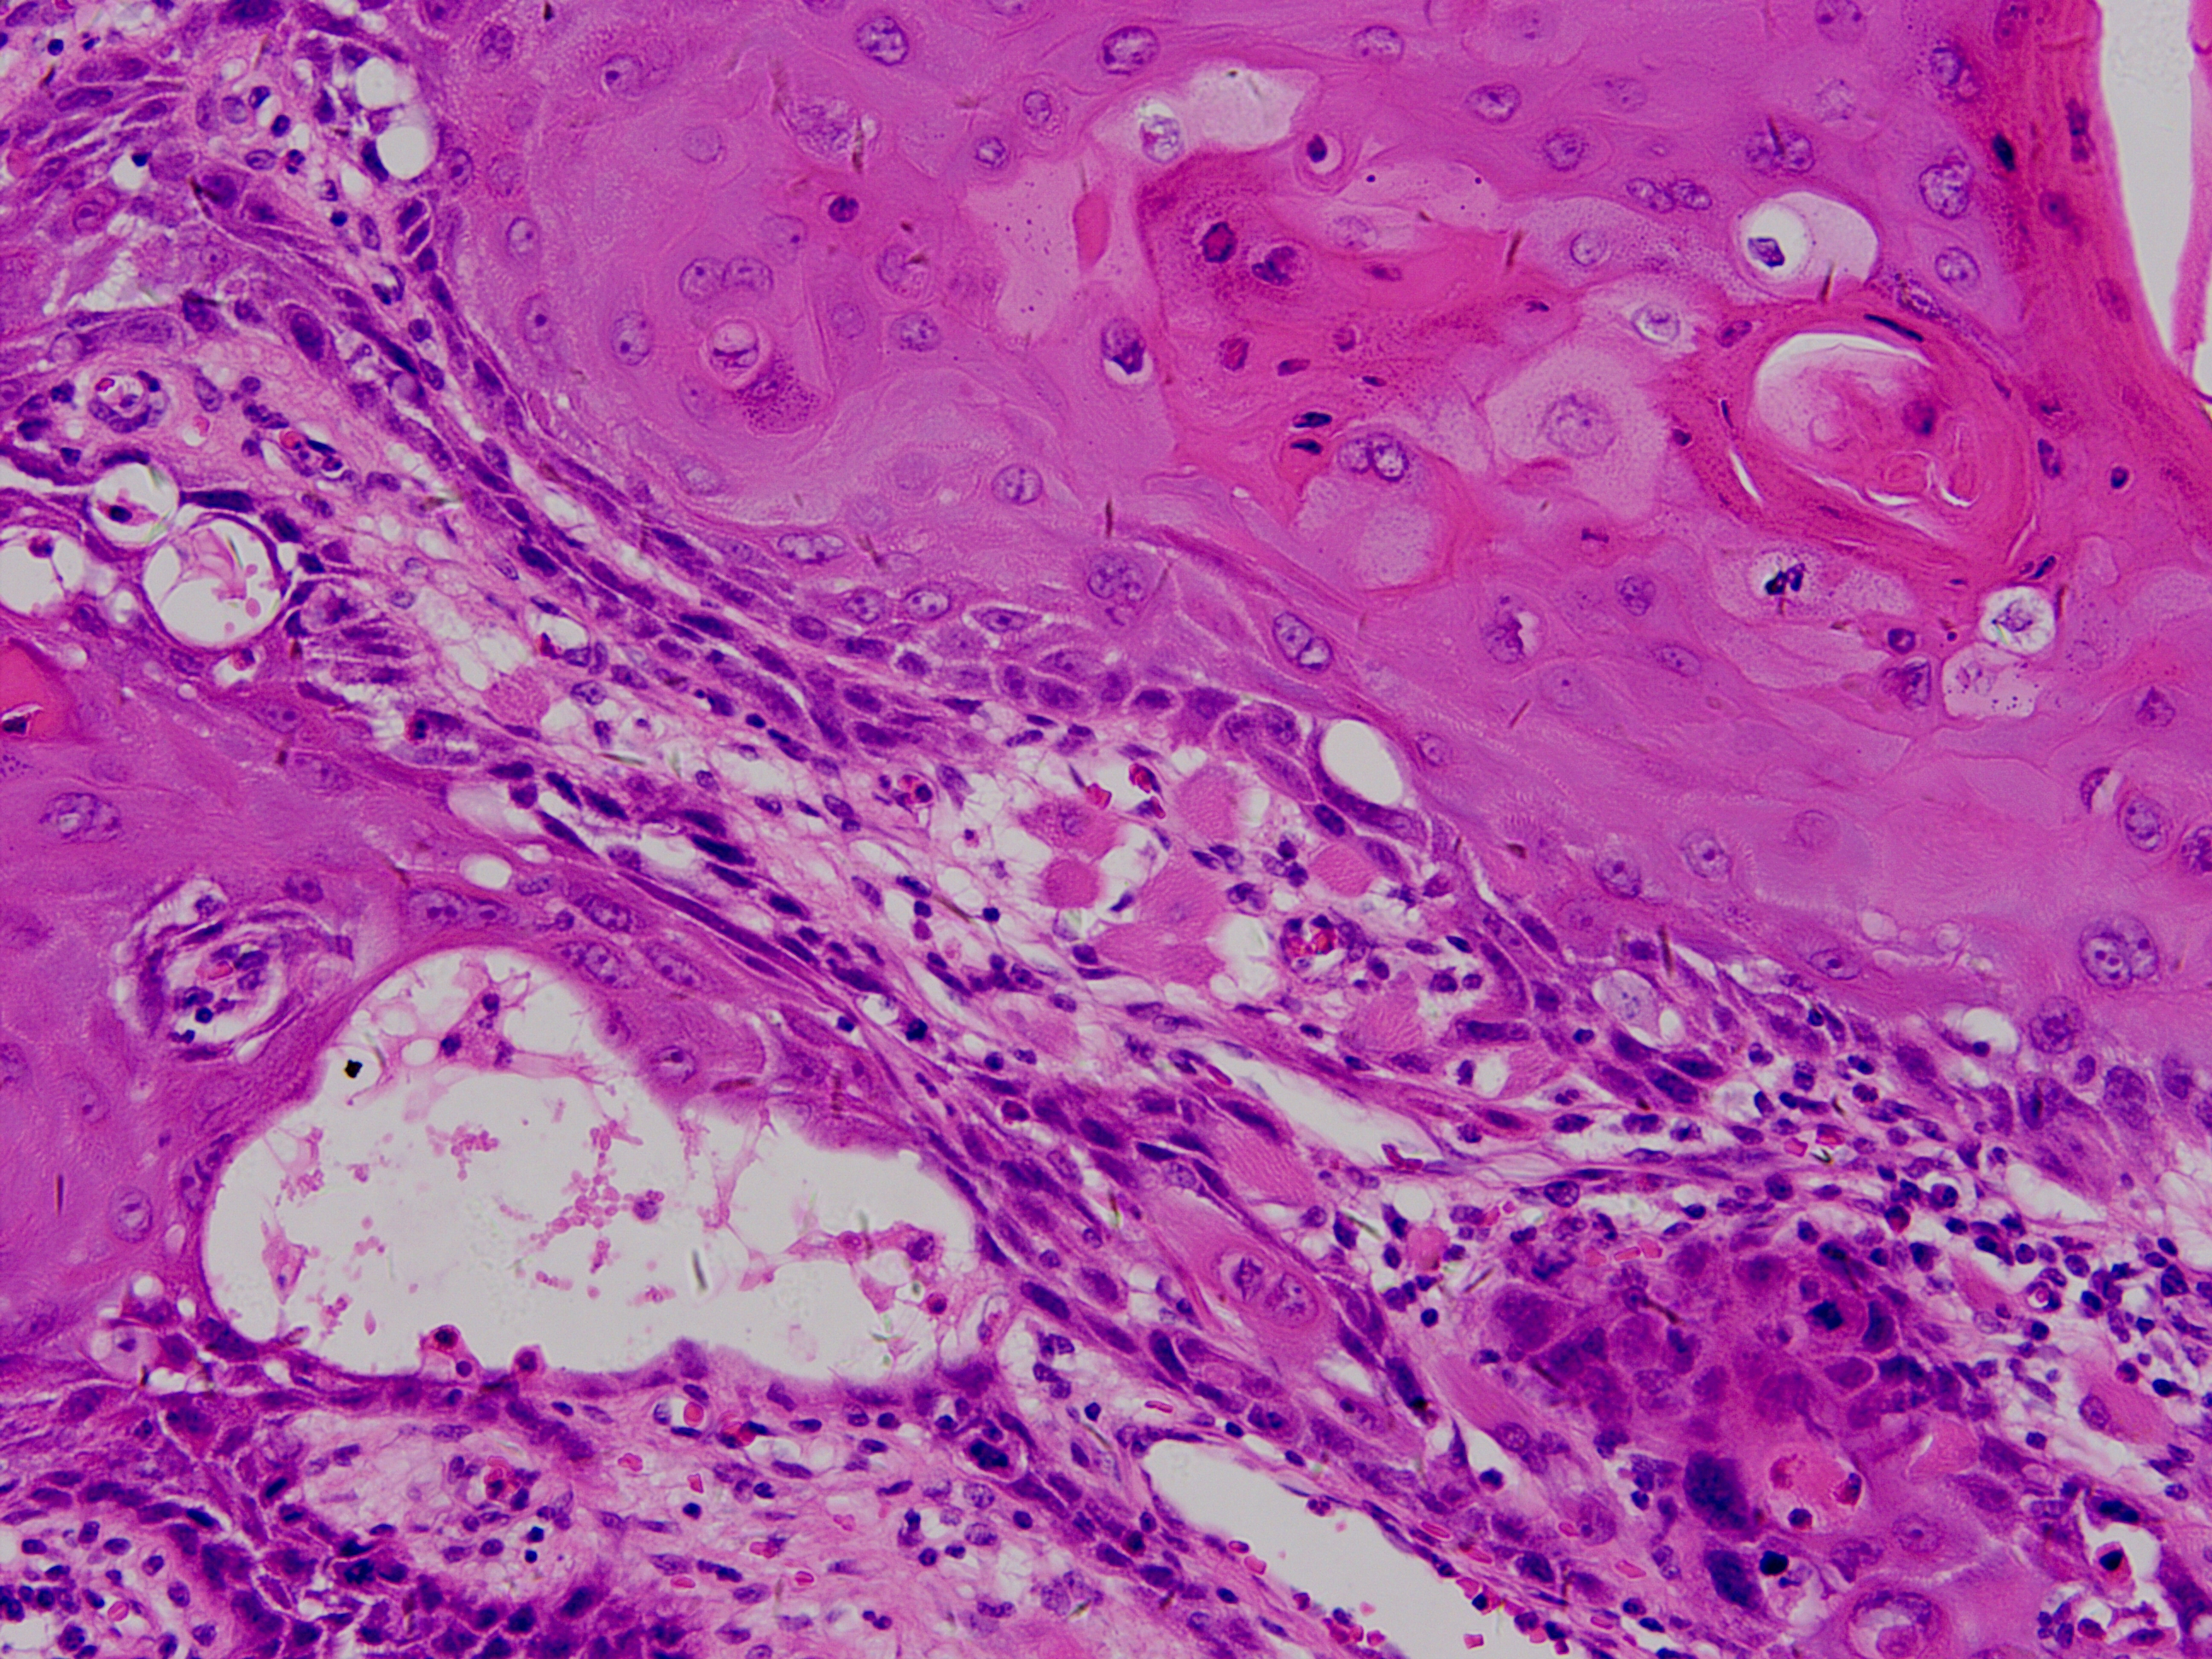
(H&E, ×200)
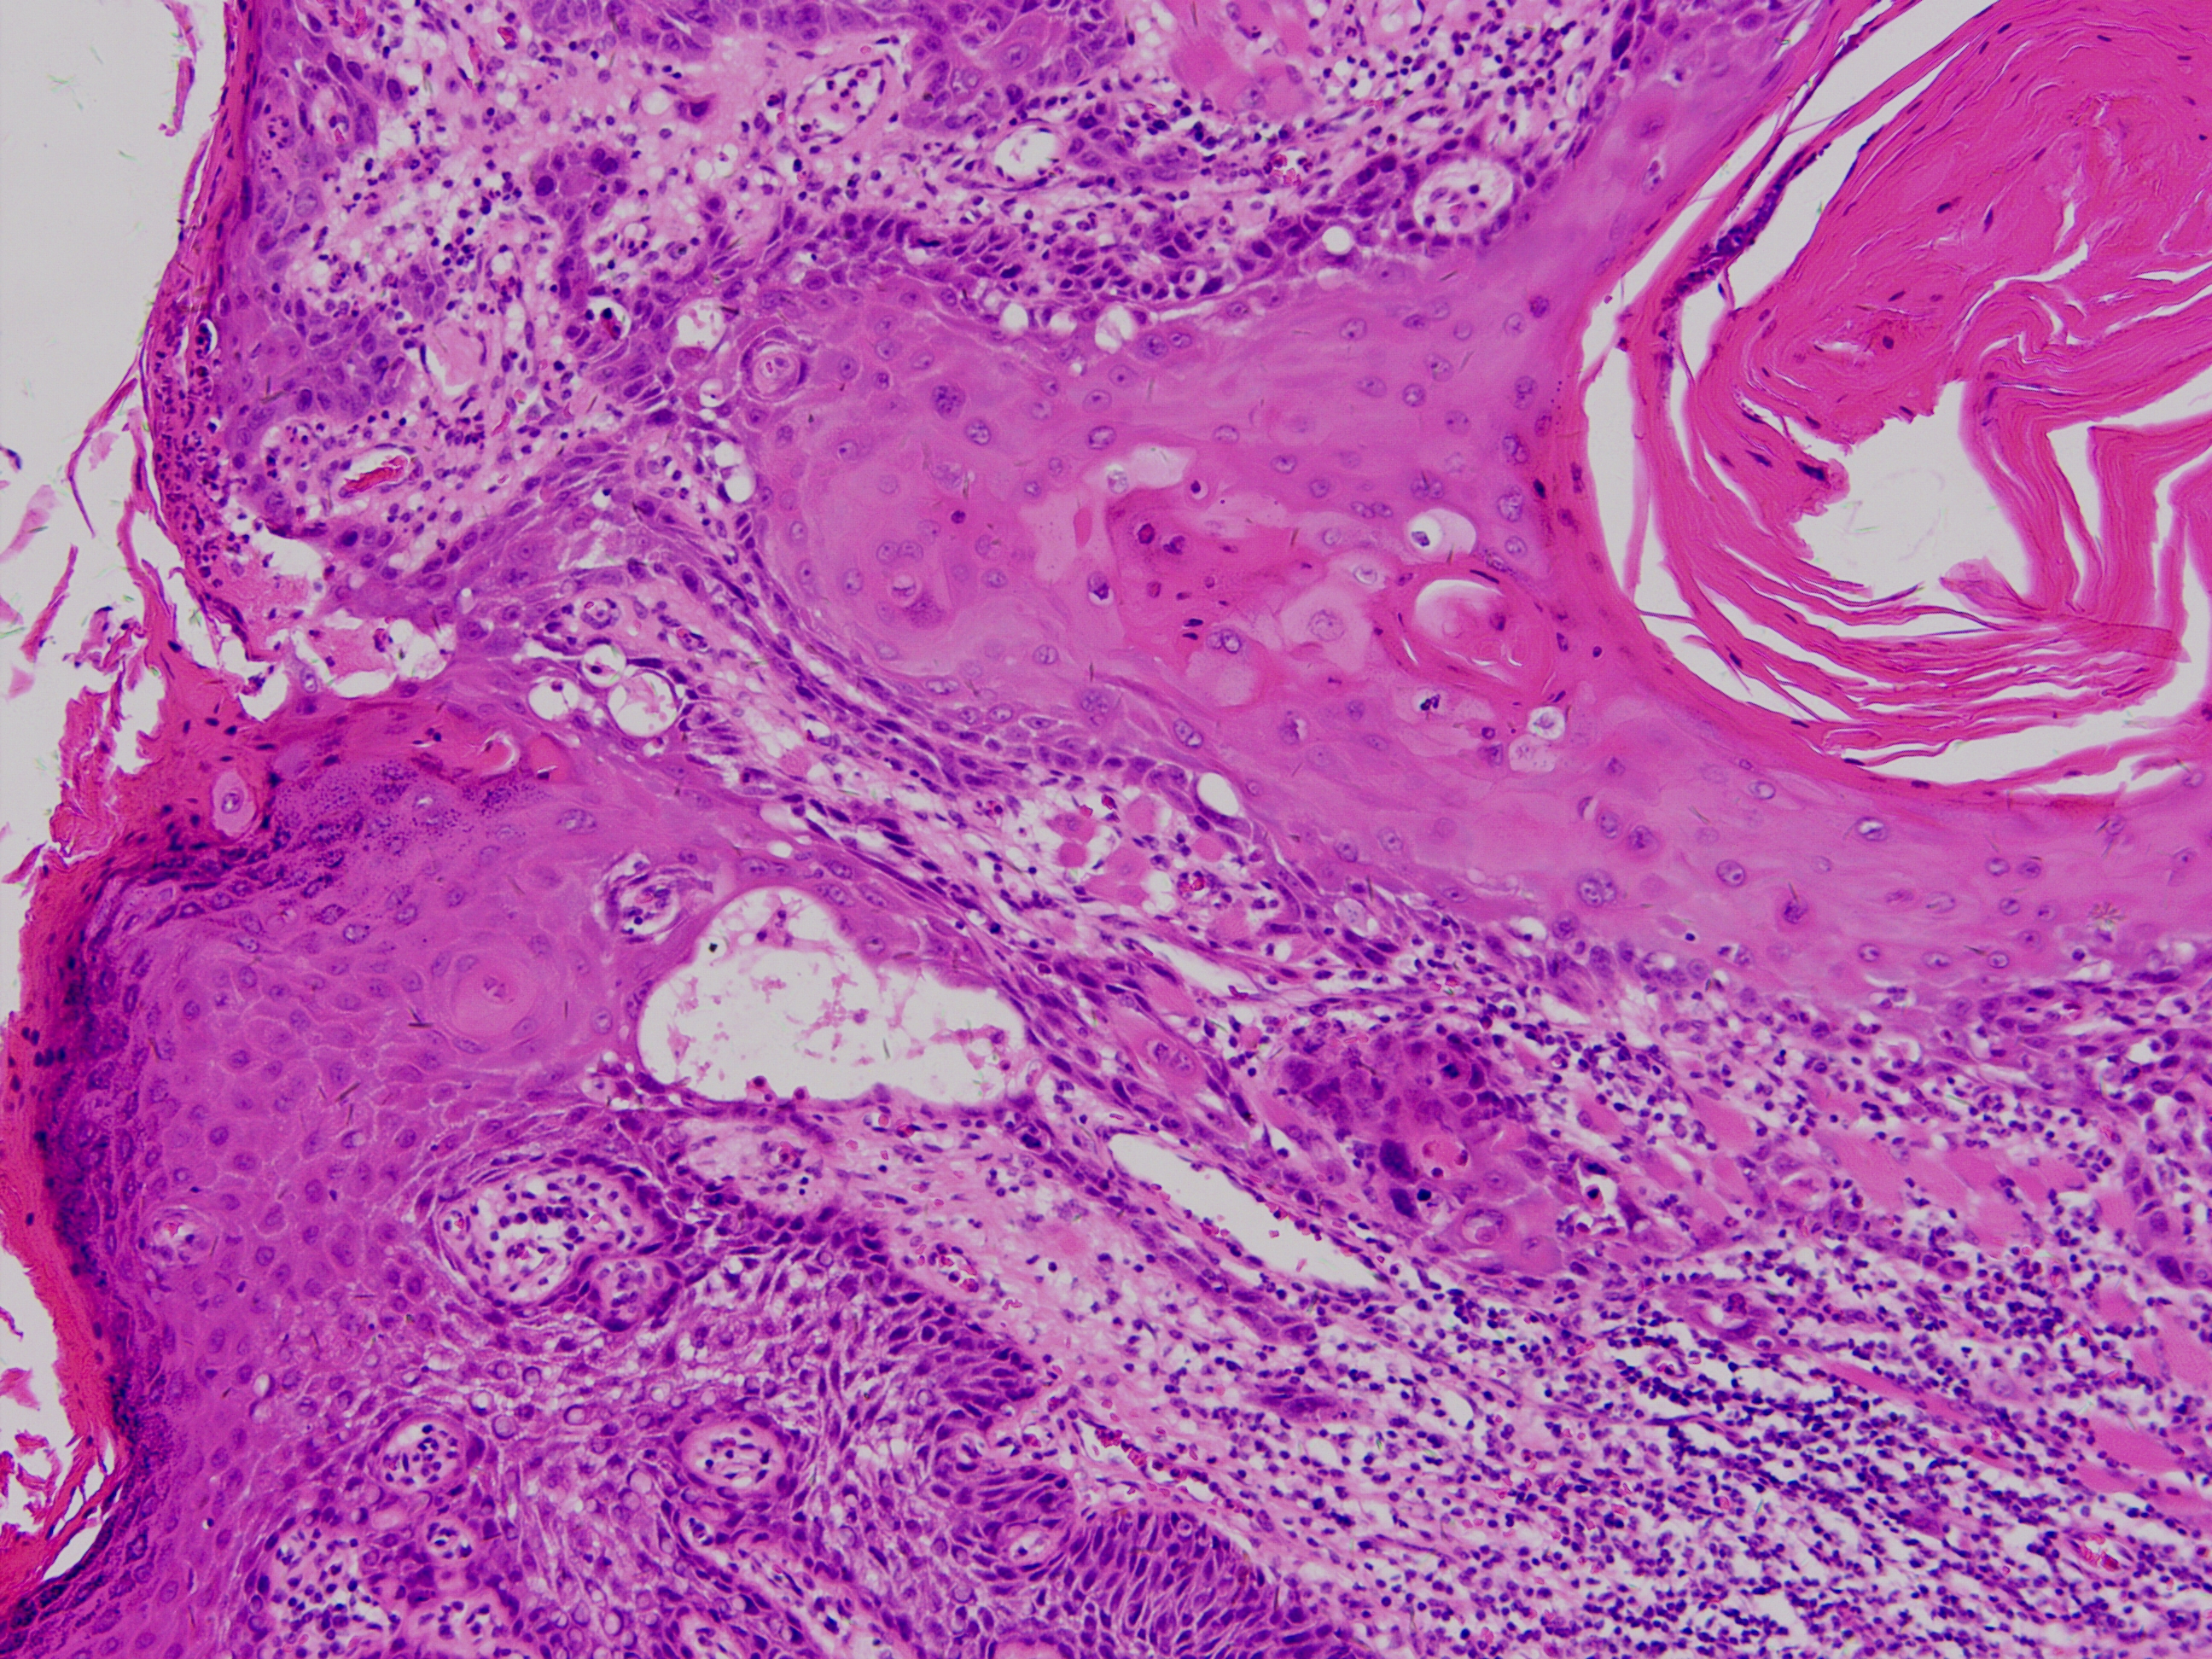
(H&E, ×100)
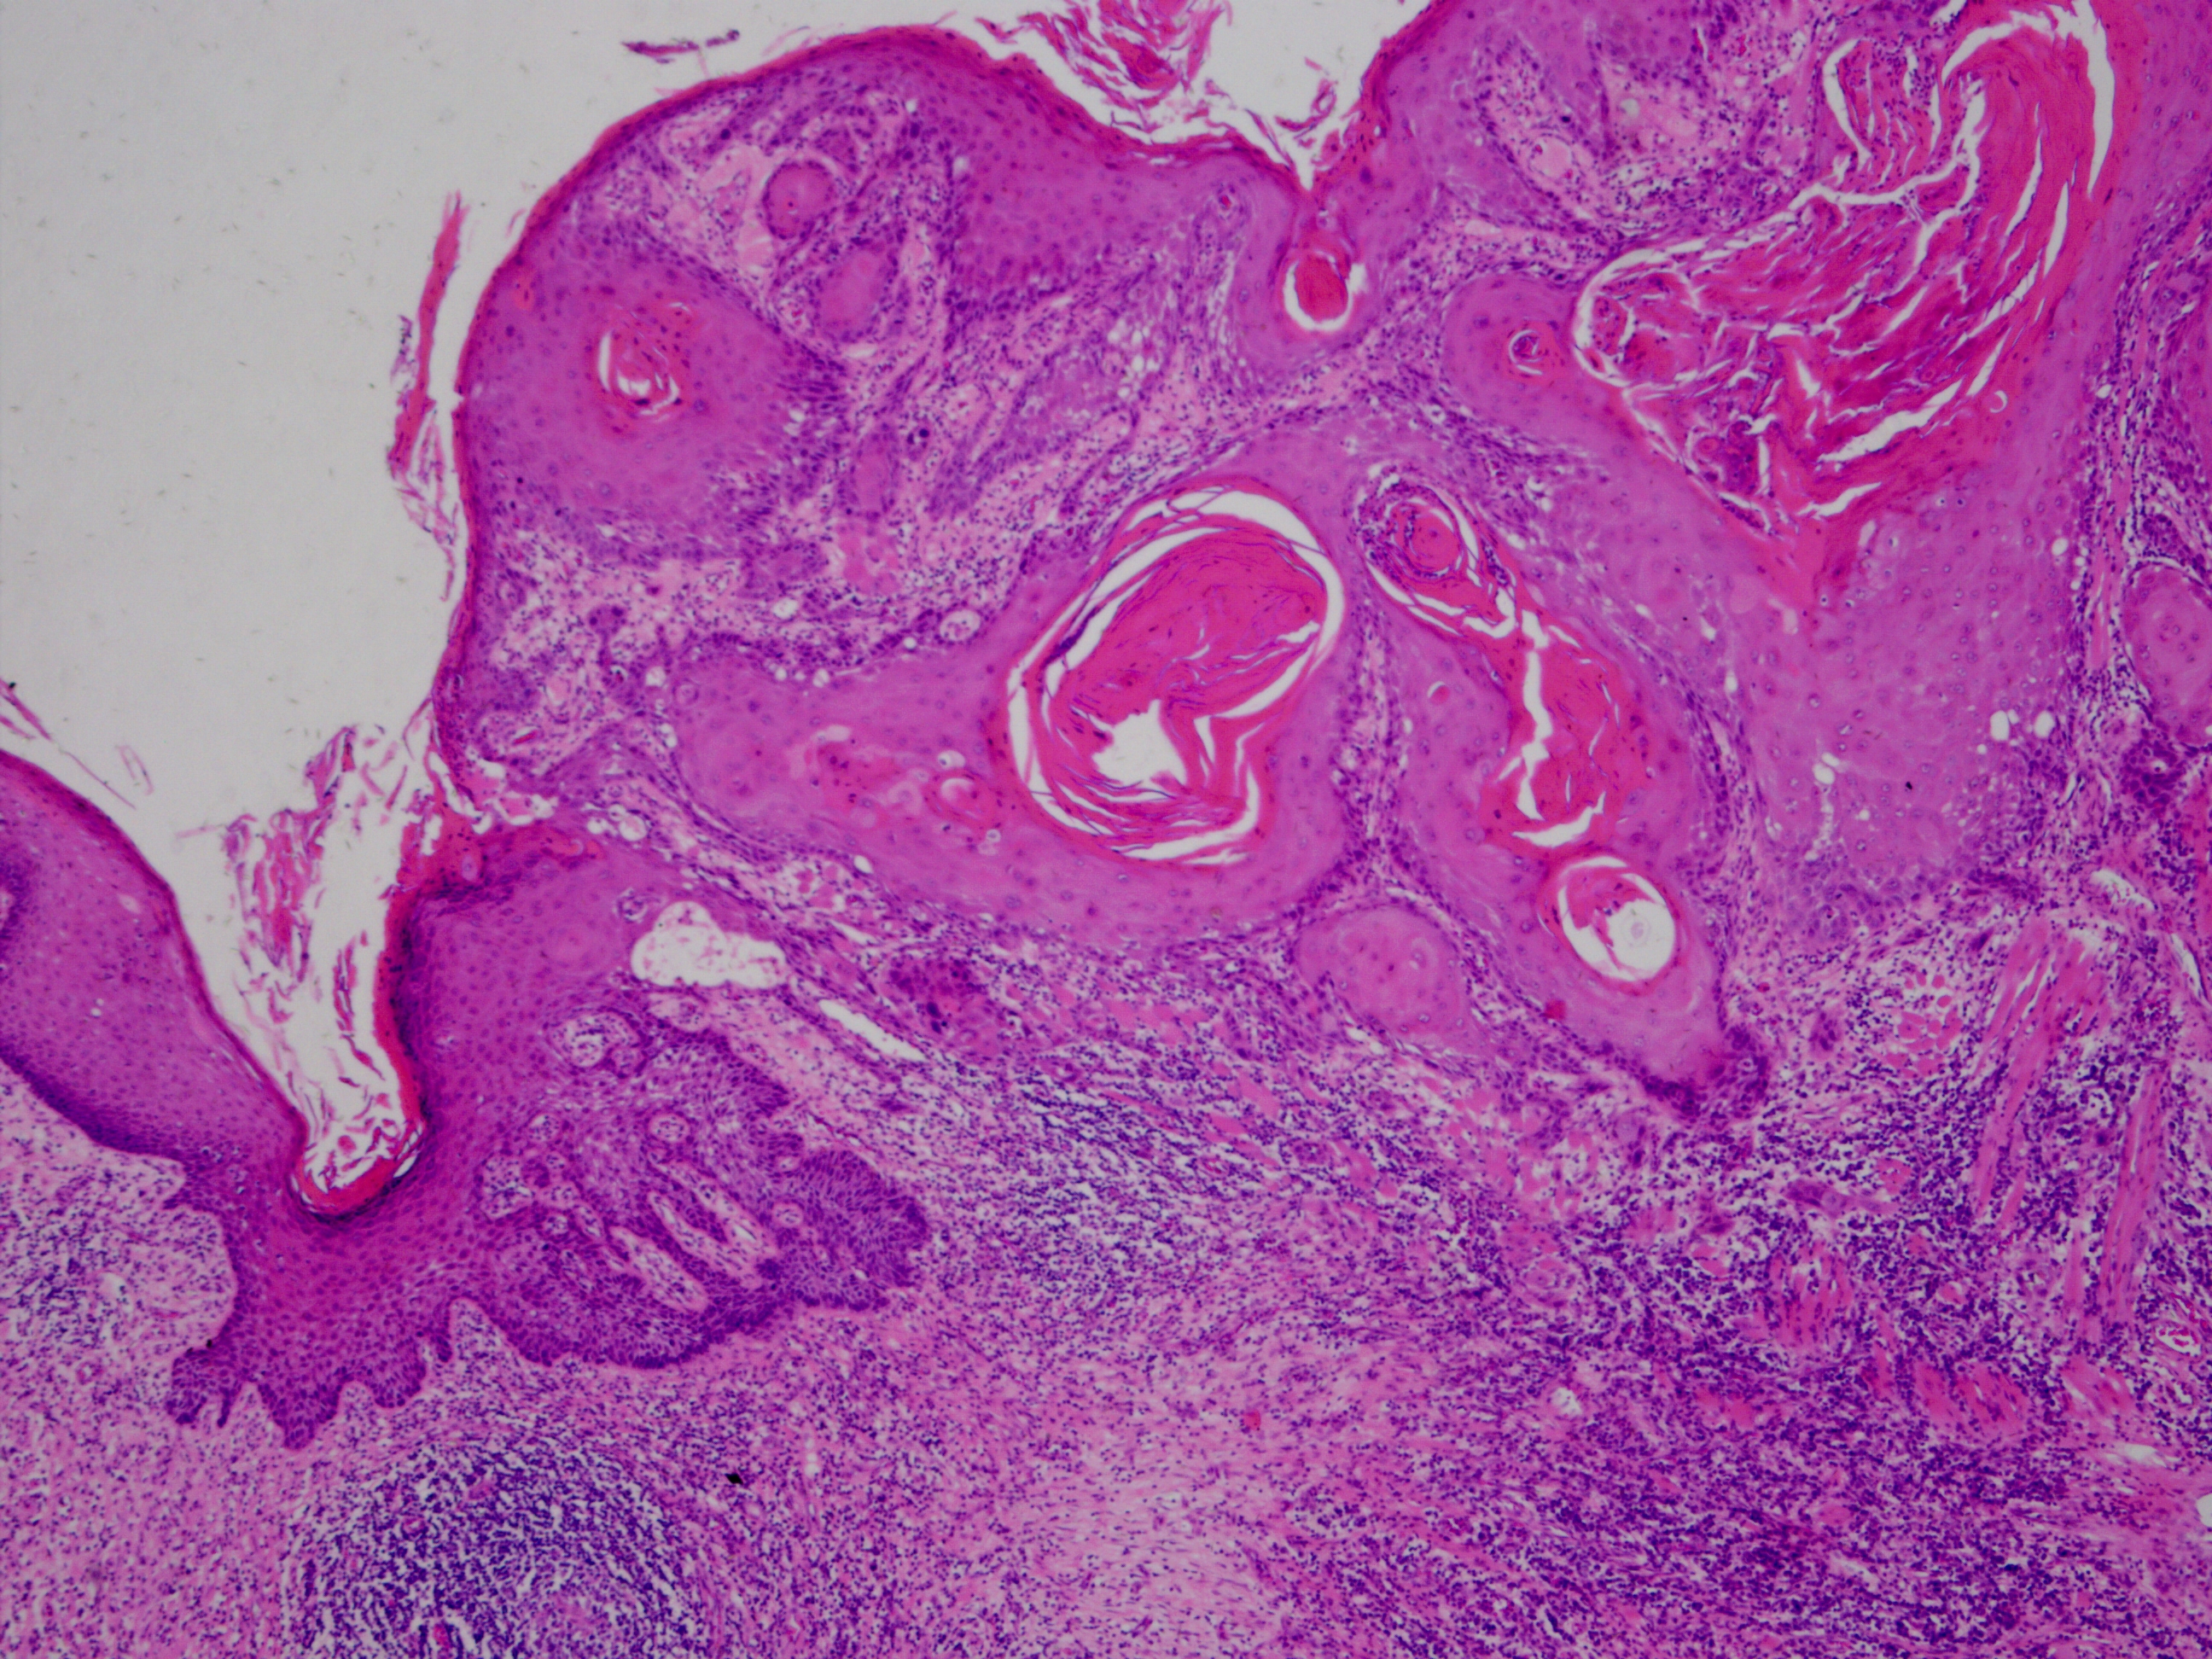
(H&E, ×40)
Formalin-fixed, paraffin-embedded tissue from the oral cavity or oropharynx, stained with H&E; three views of one area from the tumor.
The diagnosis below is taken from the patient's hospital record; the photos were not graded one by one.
The tumor was diagnosed as well differentiated squamous cell carcinoma (G1).